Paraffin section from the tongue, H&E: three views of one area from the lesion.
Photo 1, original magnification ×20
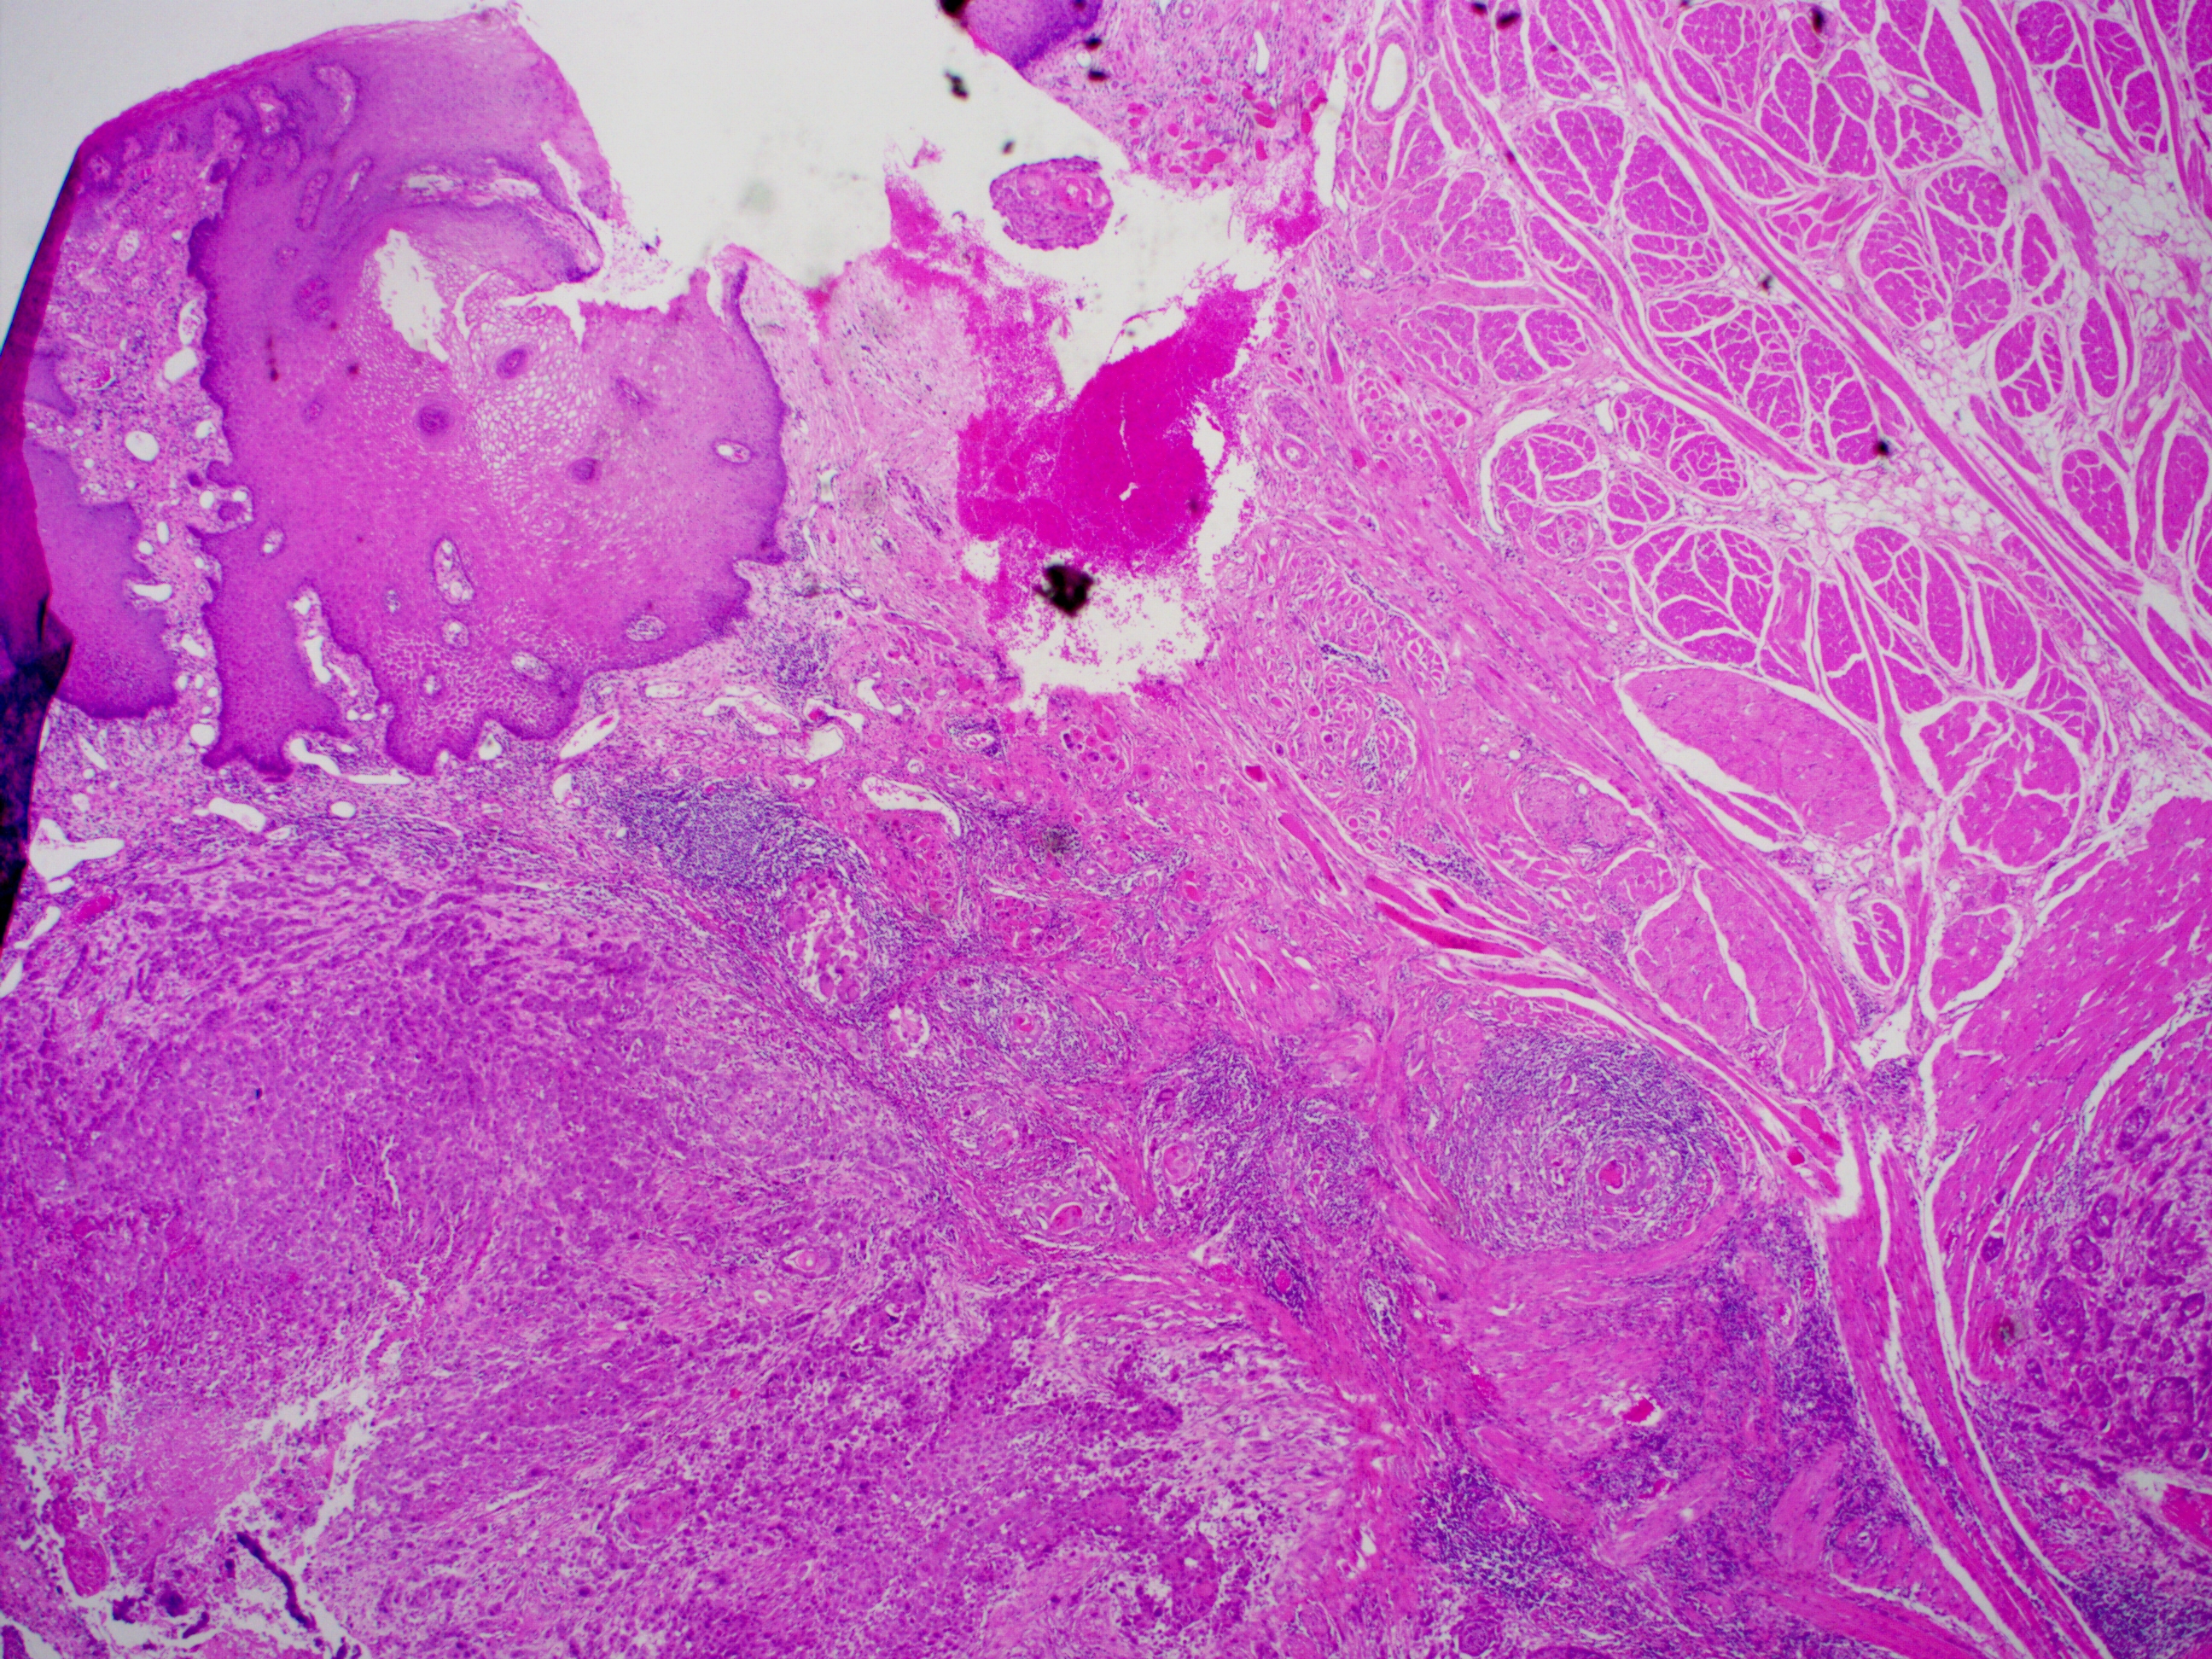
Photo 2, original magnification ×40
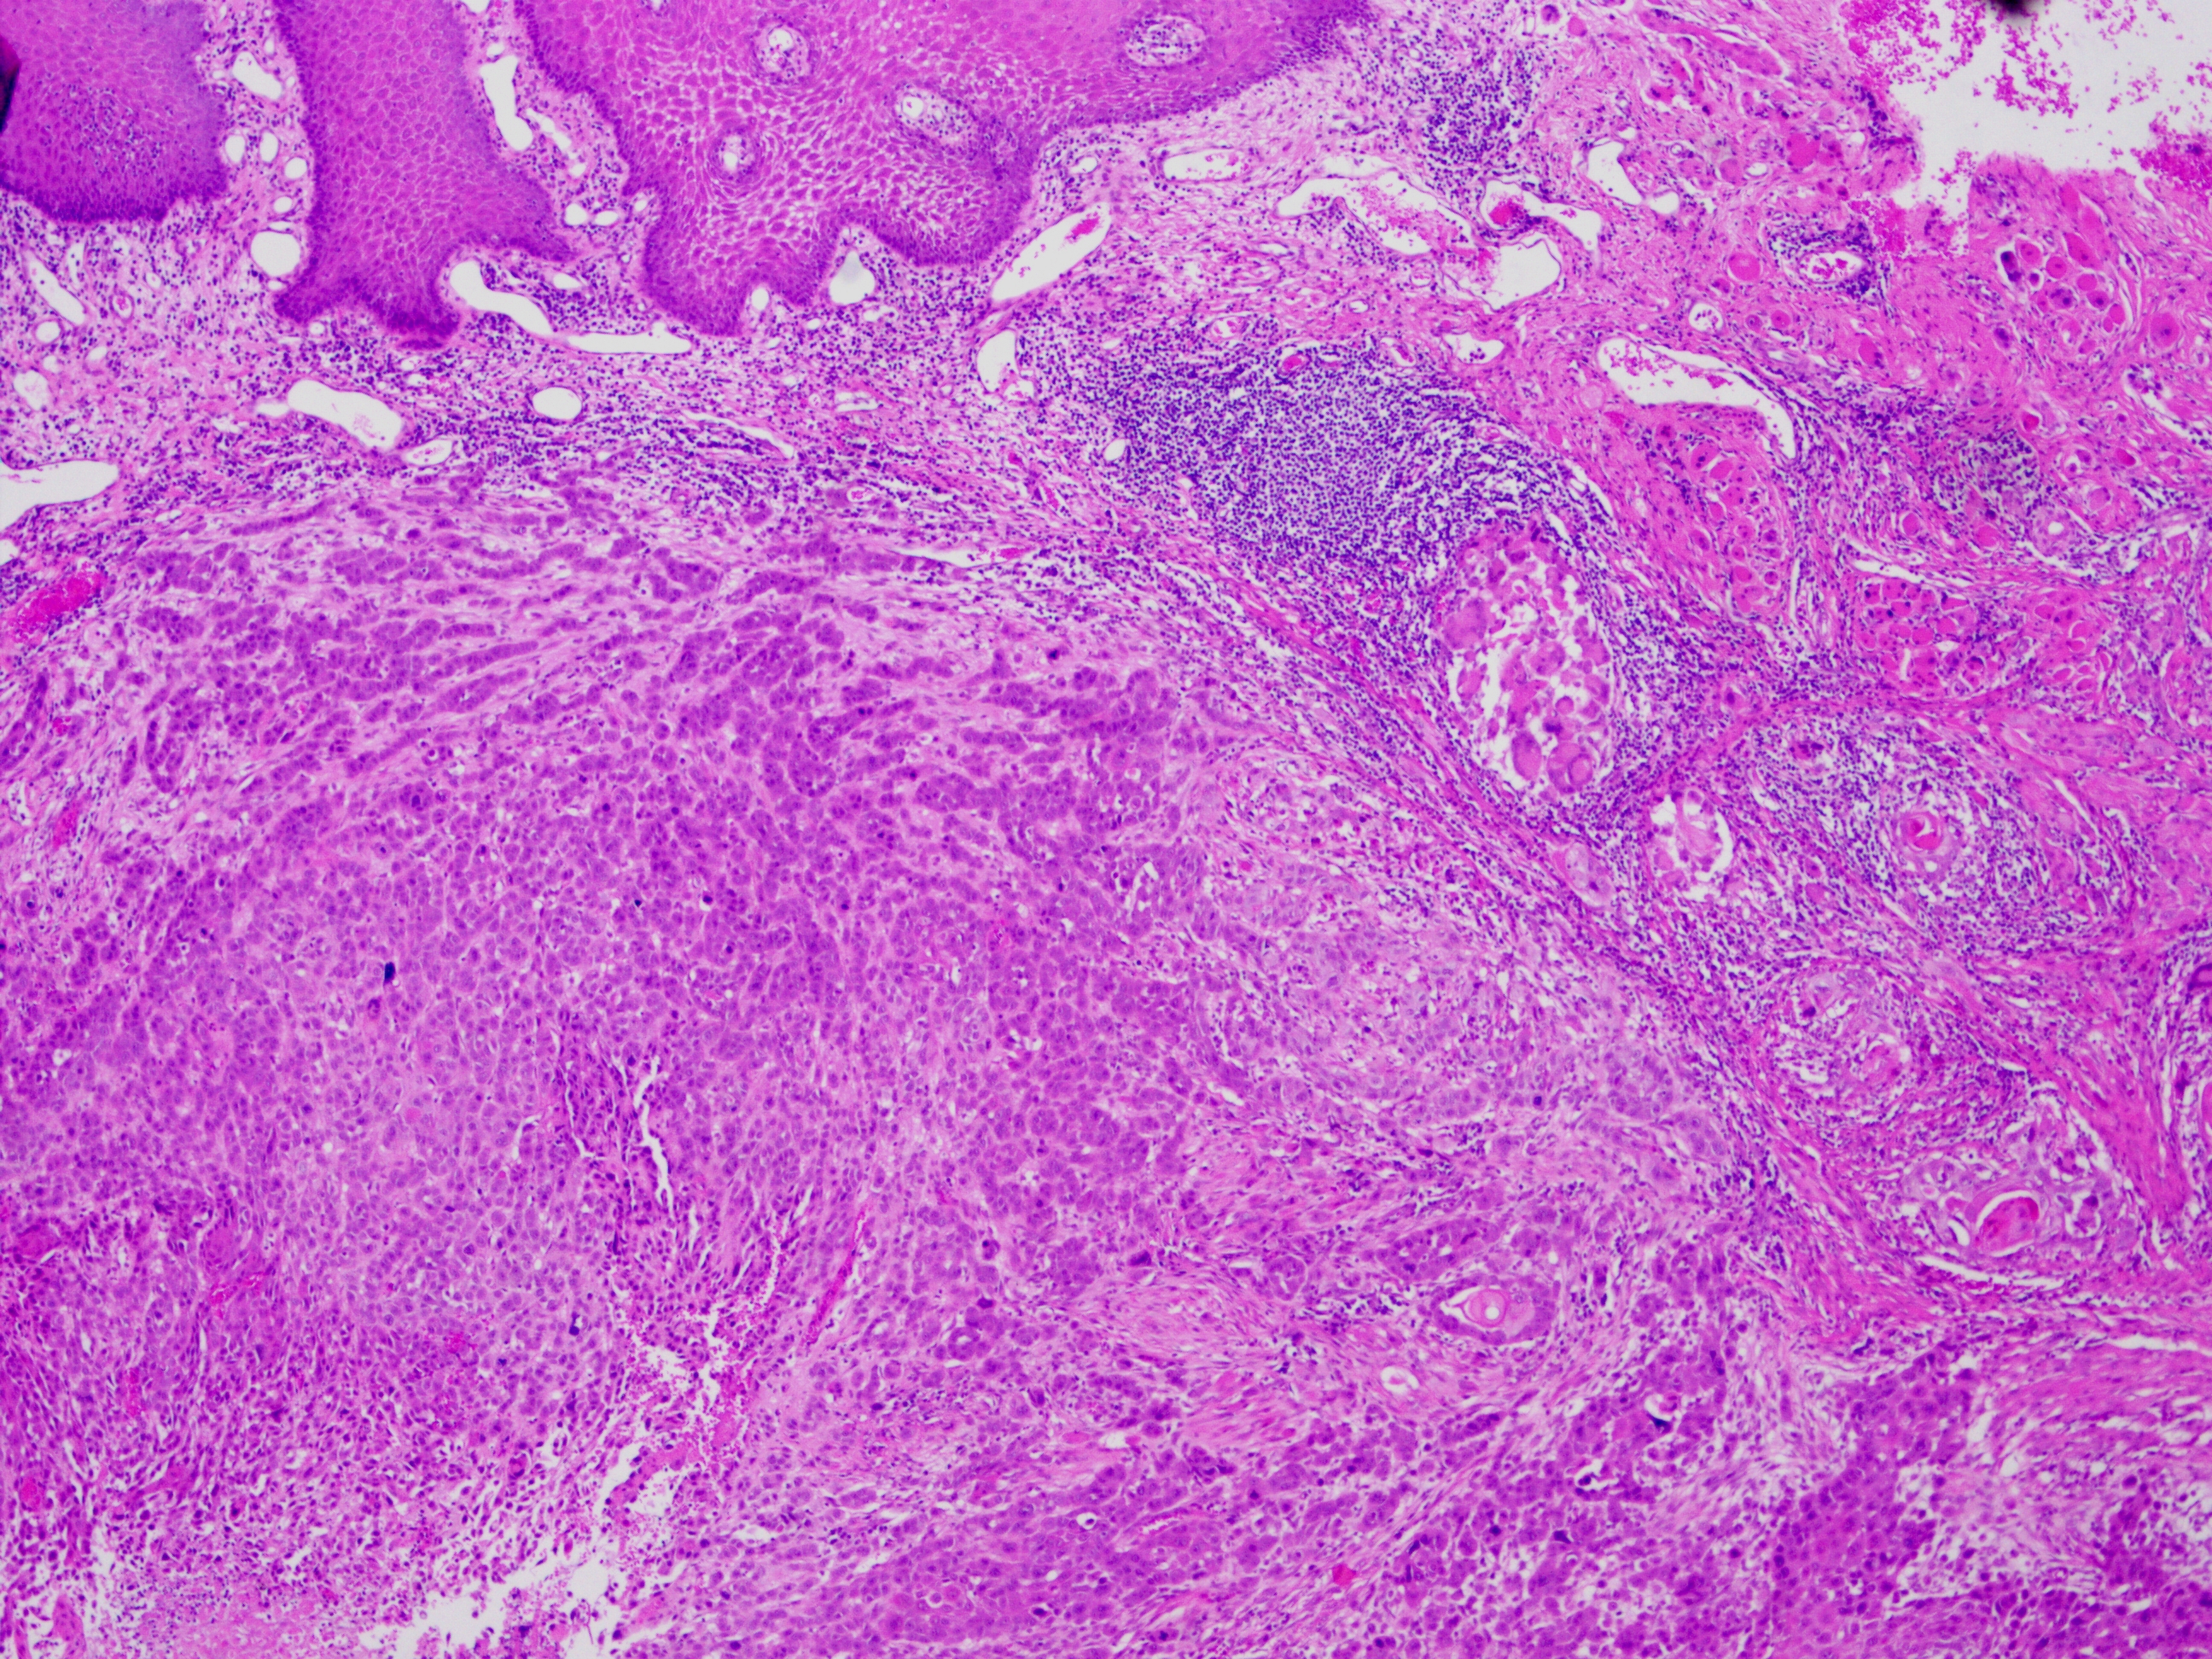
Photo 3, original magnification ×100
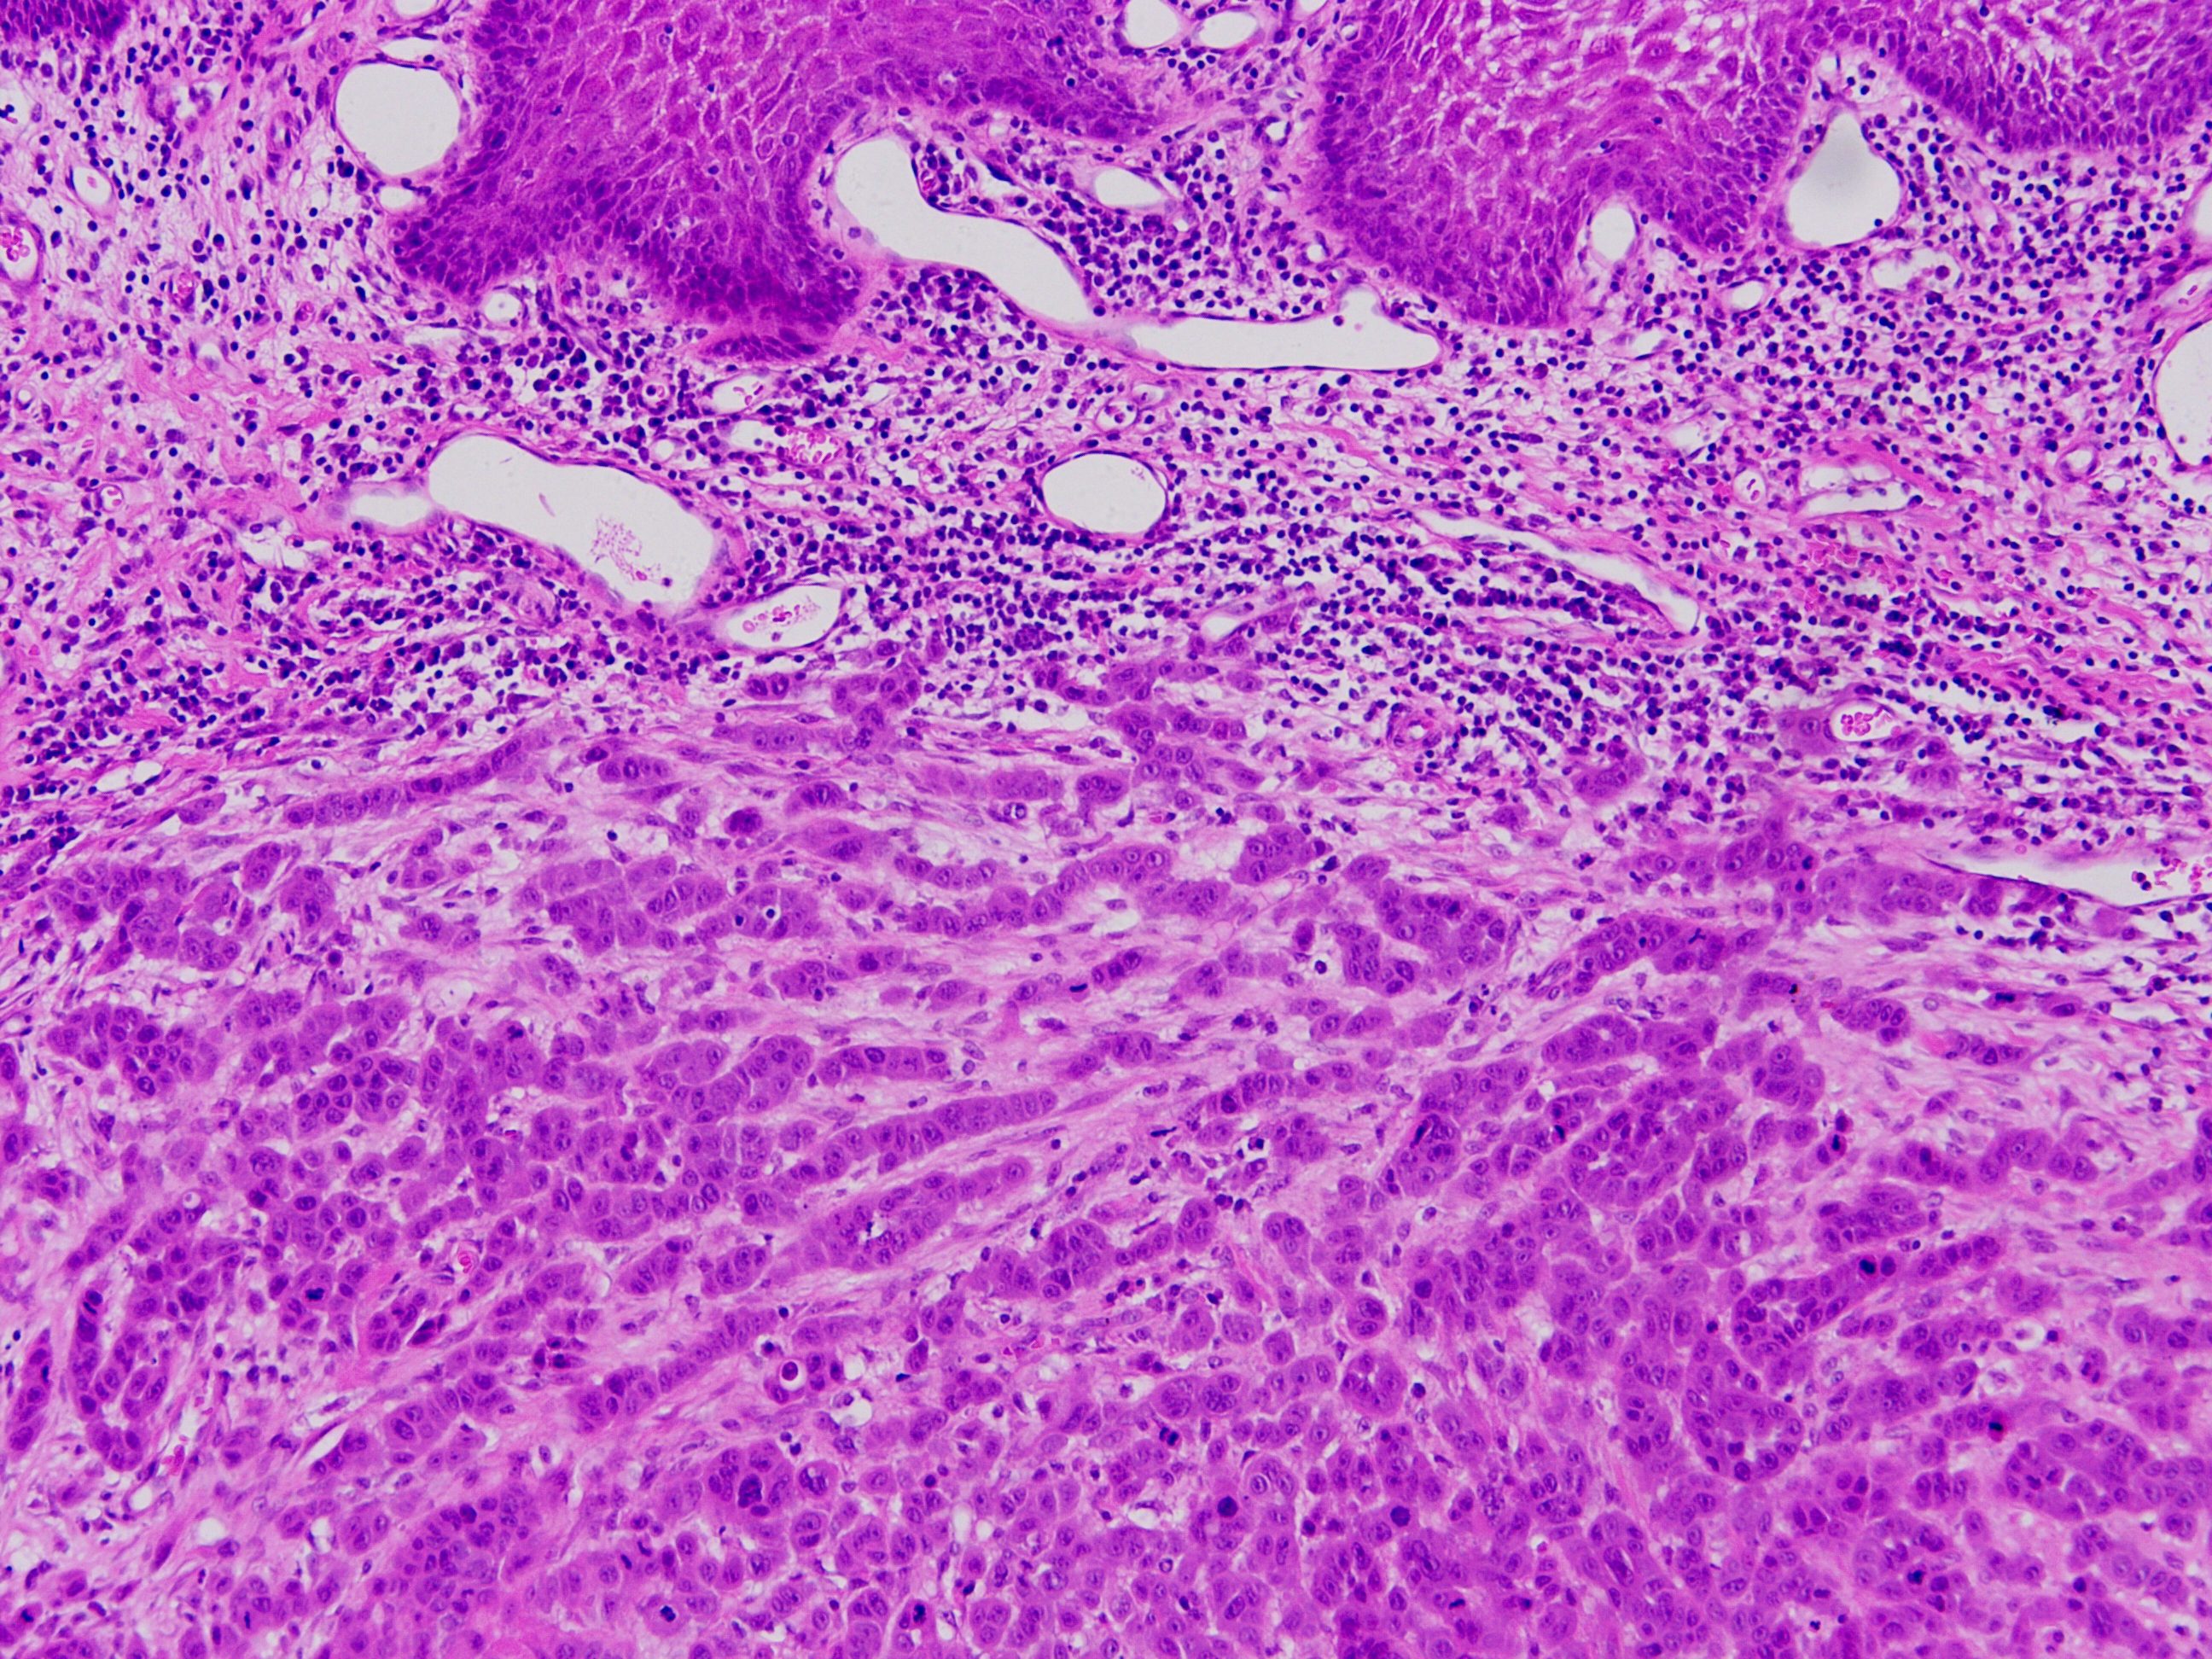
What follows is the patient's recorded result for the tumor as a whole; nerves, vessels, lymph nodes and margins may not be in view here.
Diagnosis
Poorly differentiated oral squamous cell carcinoma.
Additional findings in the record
The record also documents perineural invasion (PNI). The record does not list vascular invasion or lymph node metastasis. The surgical margin was recorded as negative.